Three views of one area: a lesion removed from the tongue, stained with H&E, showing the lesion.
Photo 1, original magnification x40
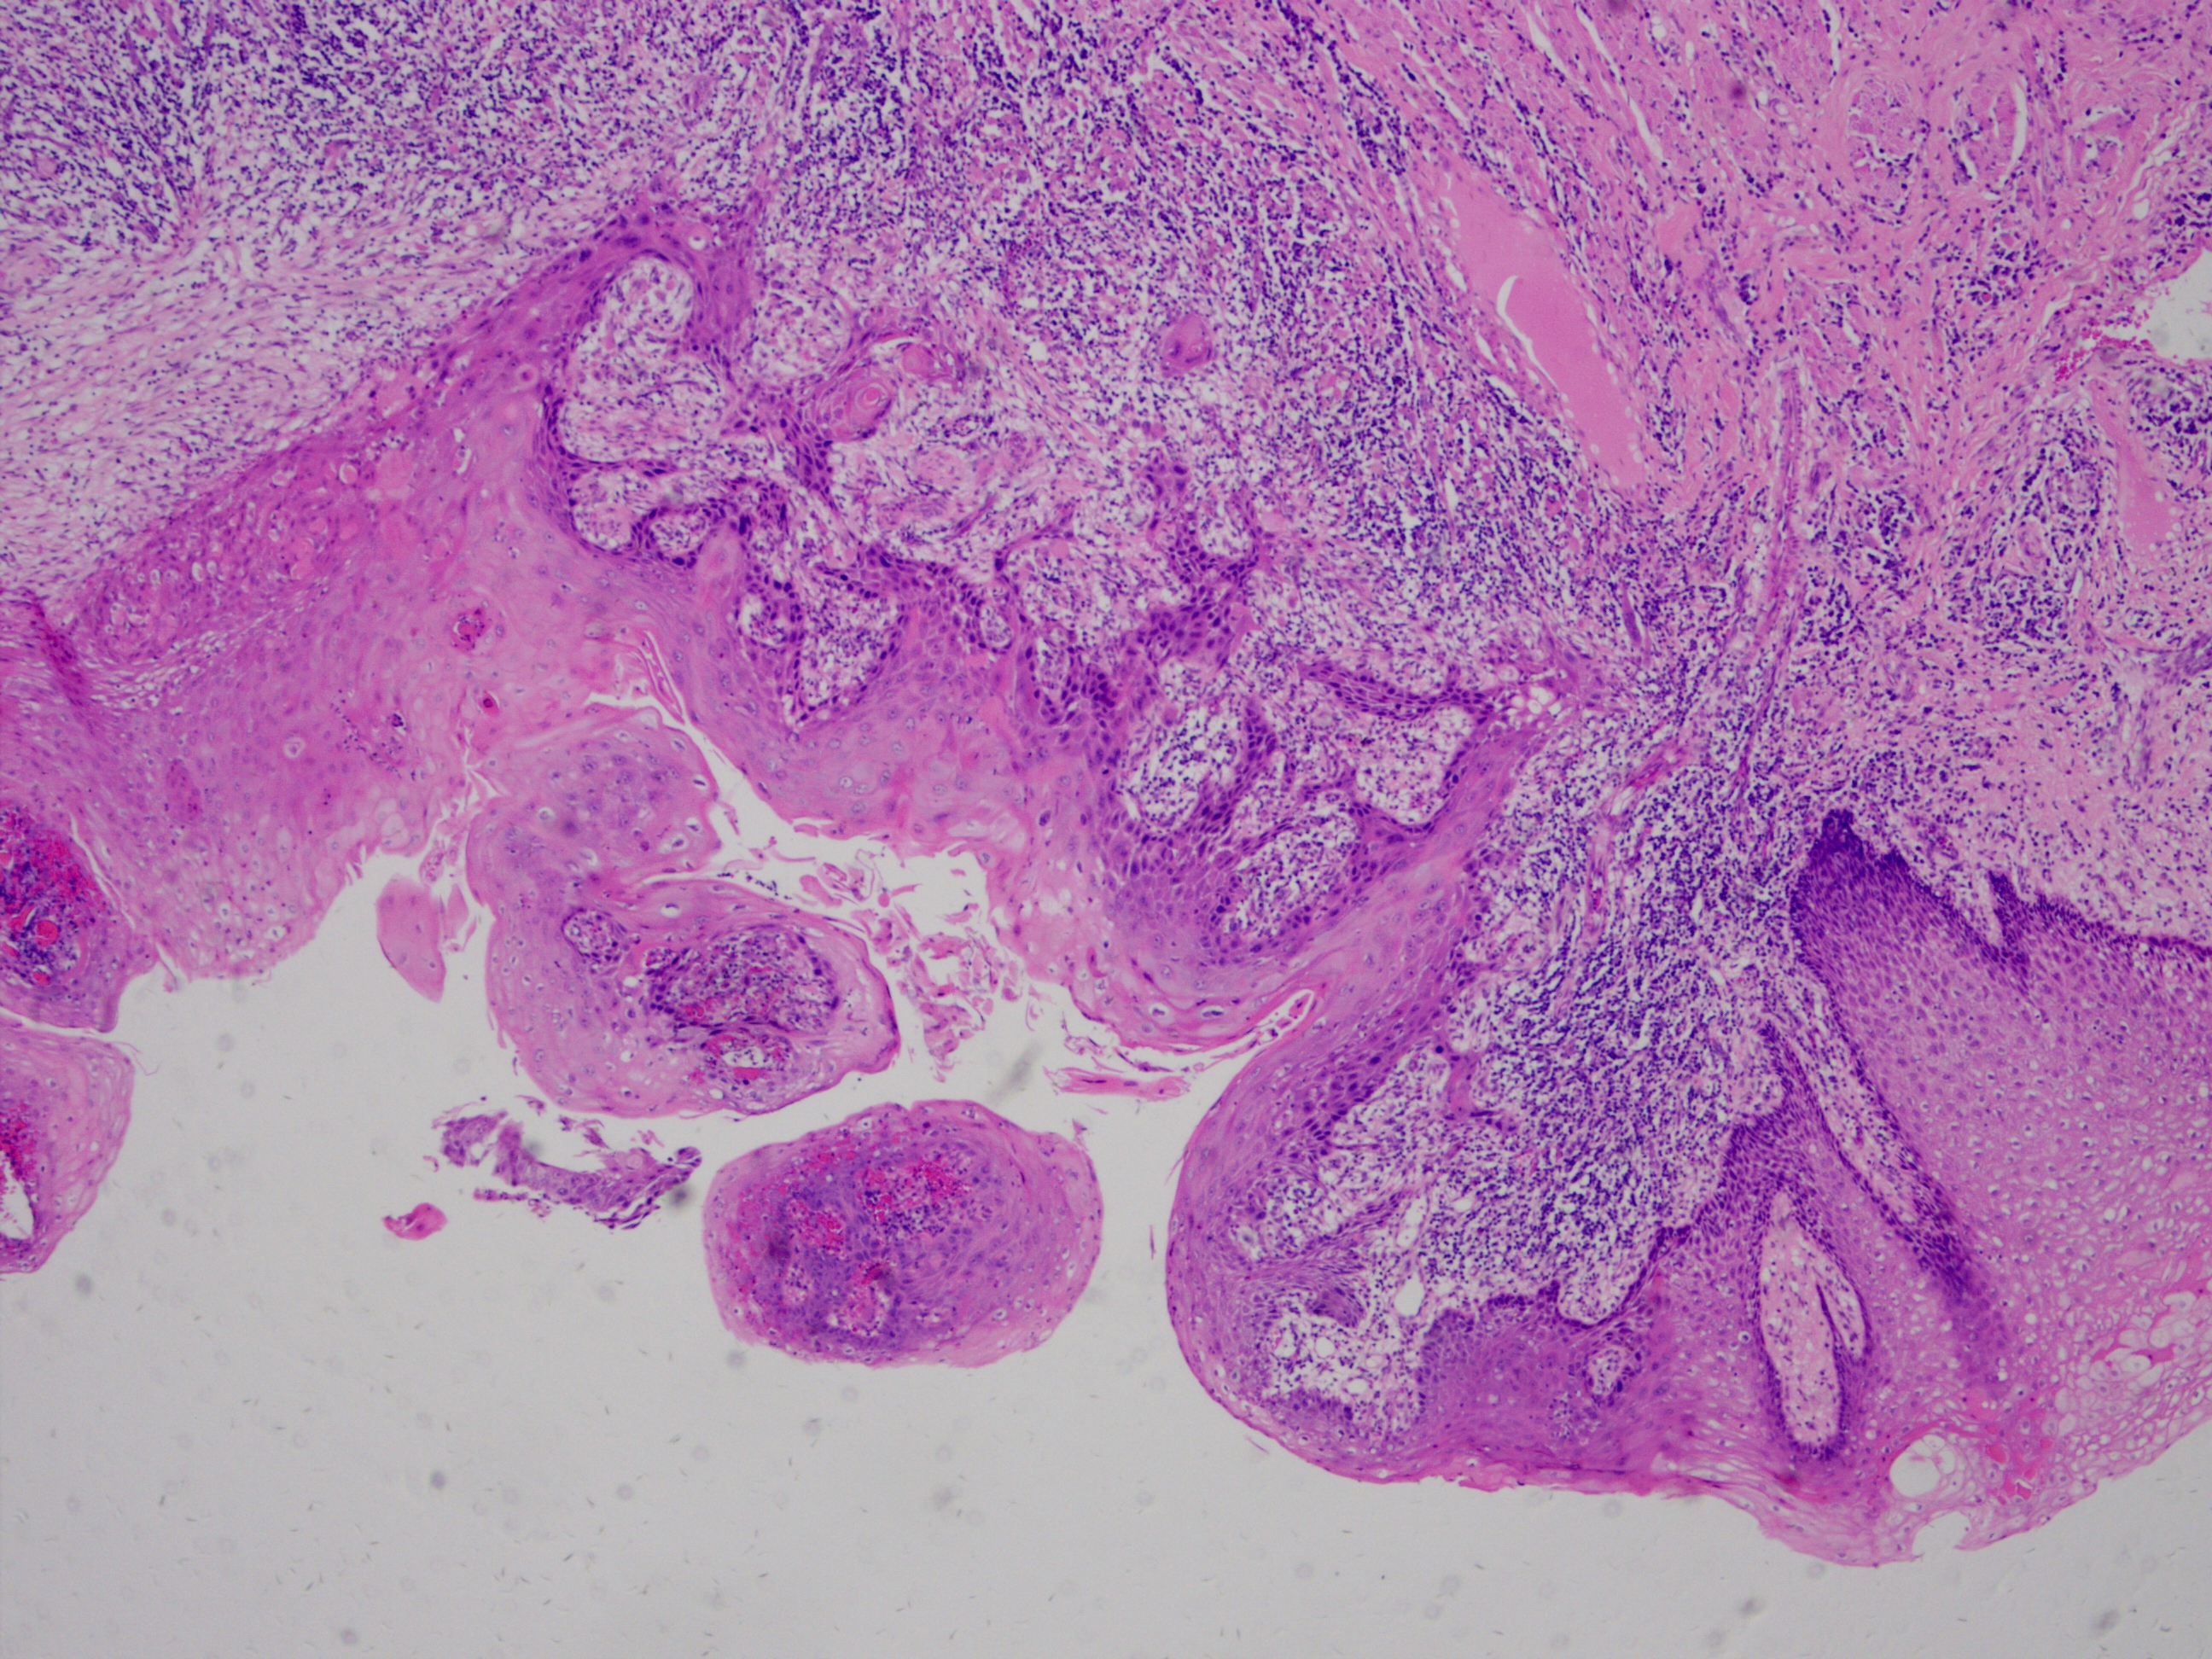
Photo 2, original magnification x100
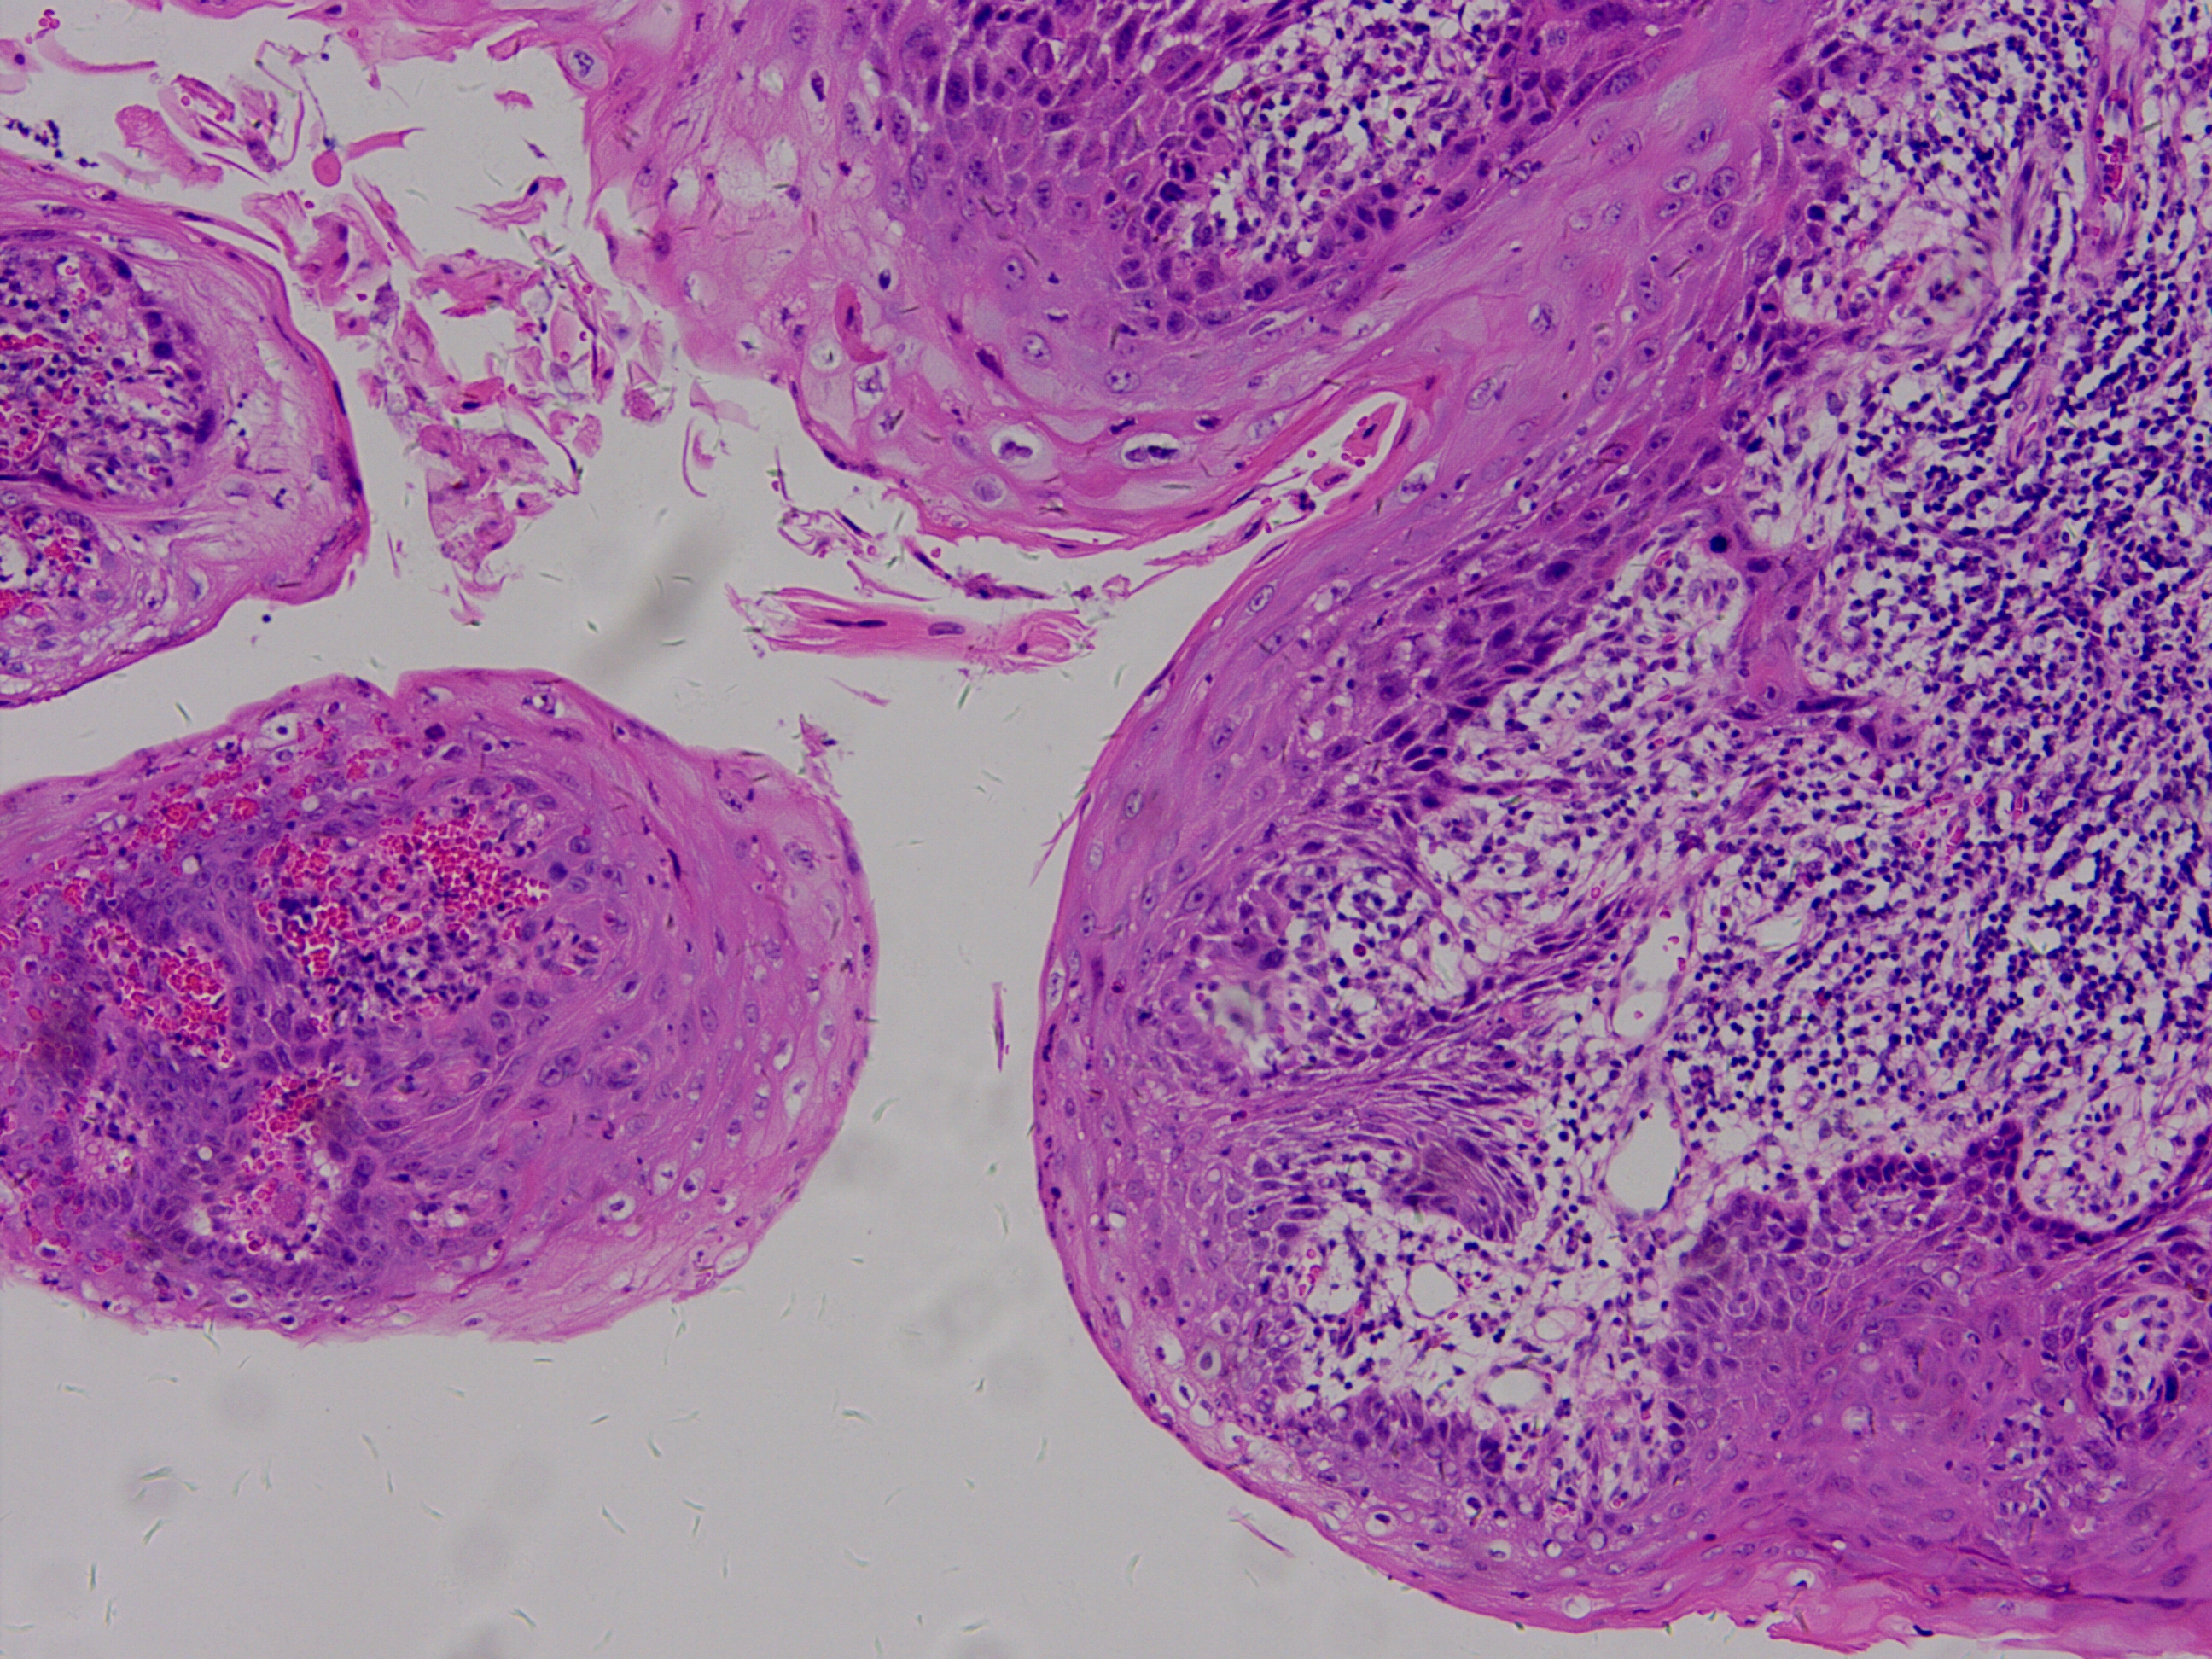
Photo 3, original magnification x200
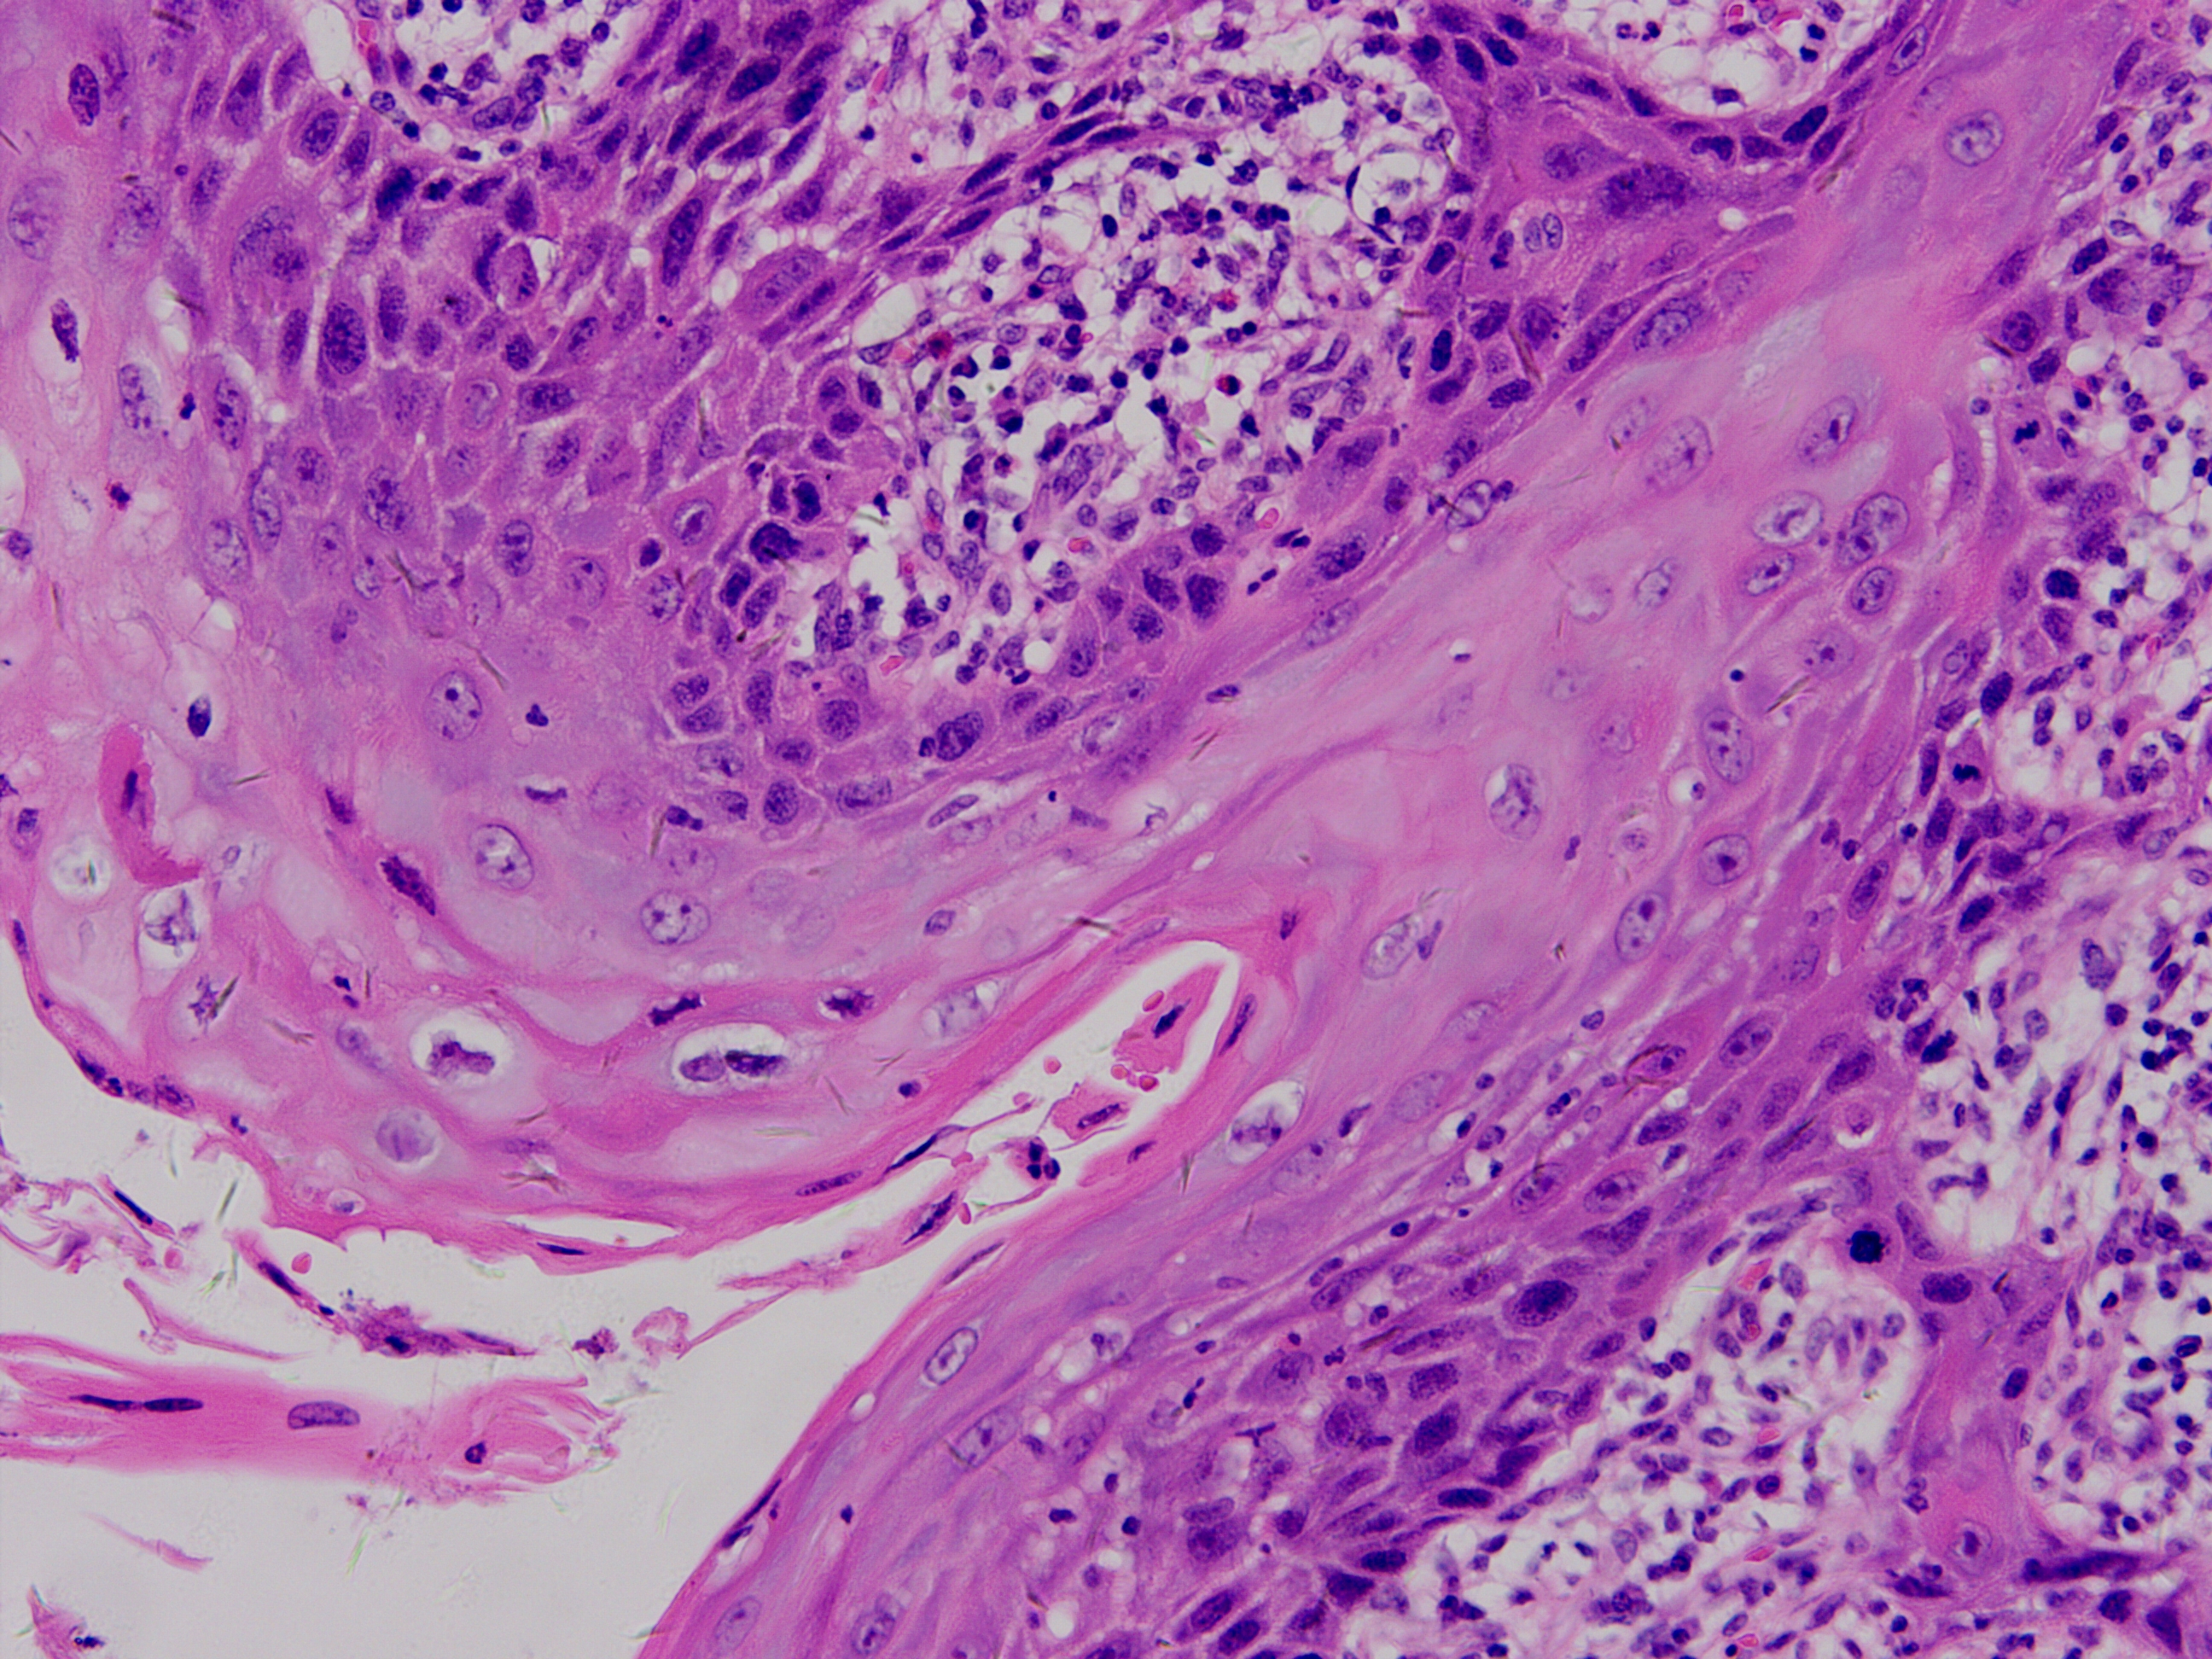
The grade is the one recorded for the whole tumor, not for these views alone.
{
  "diagnosis": "oral squamous cell carcinoma",
  "differentiation": "well differentiated"
}